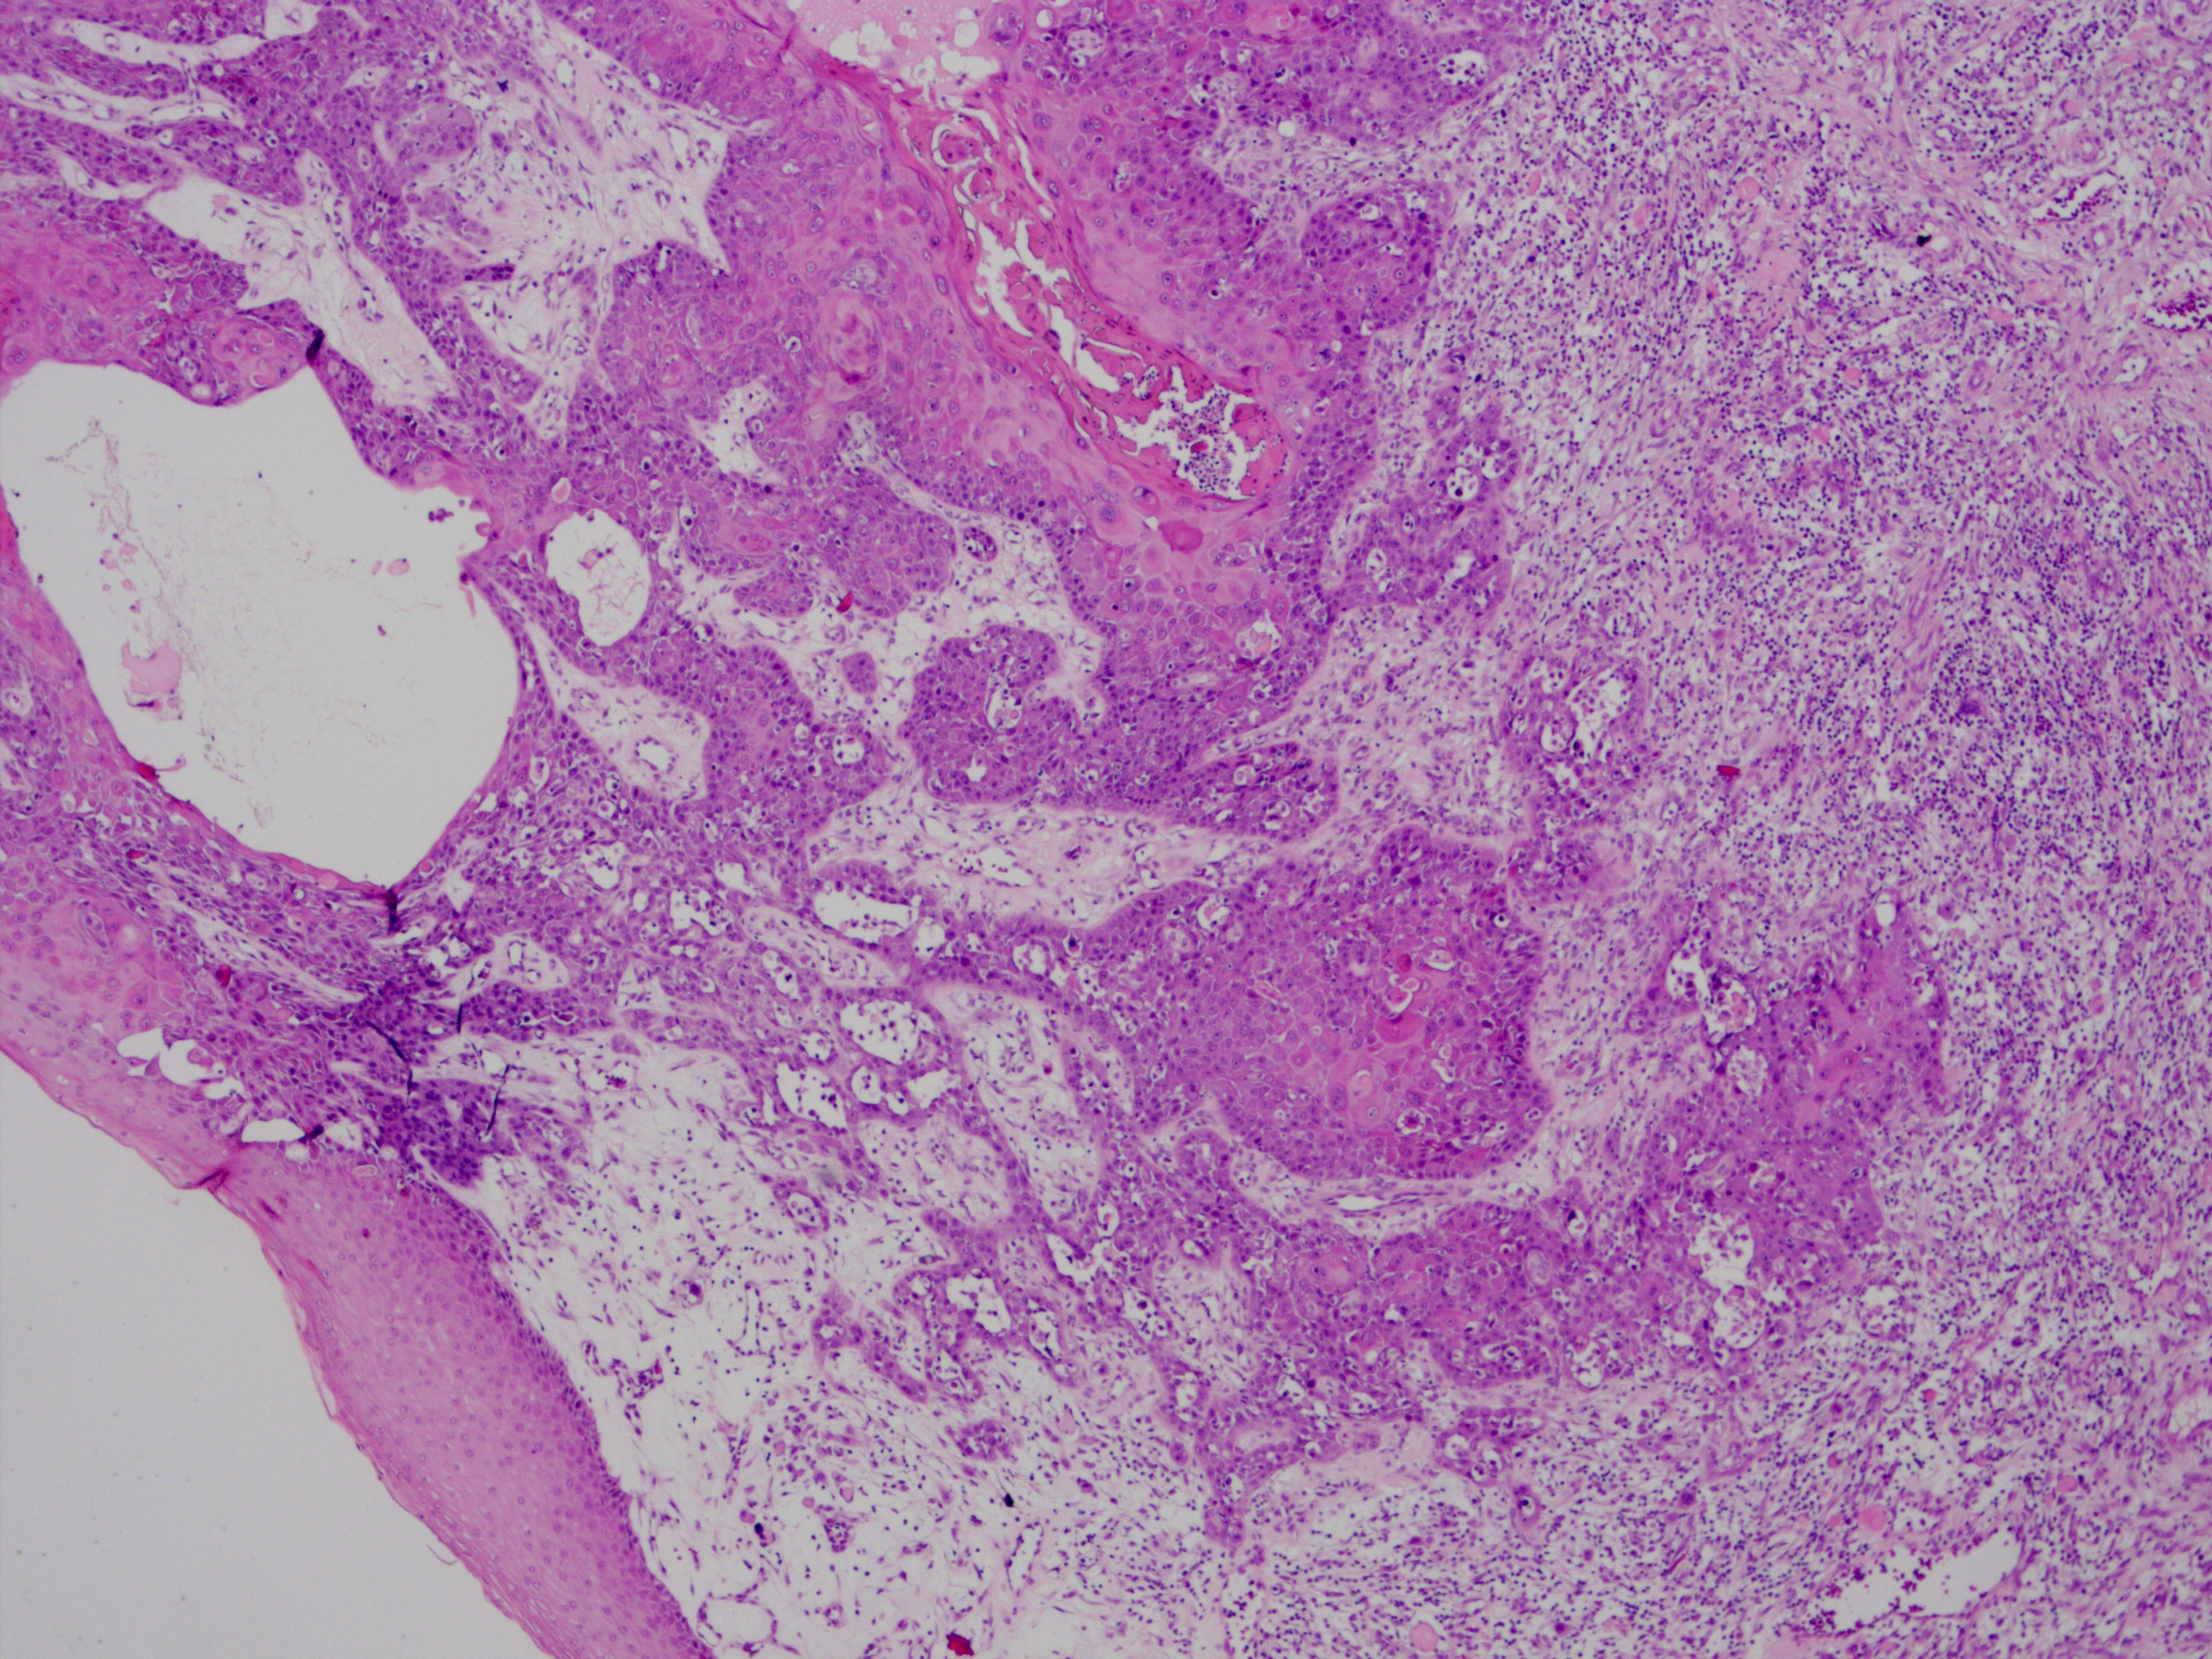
Image 1: H&E stain, 4x objective.
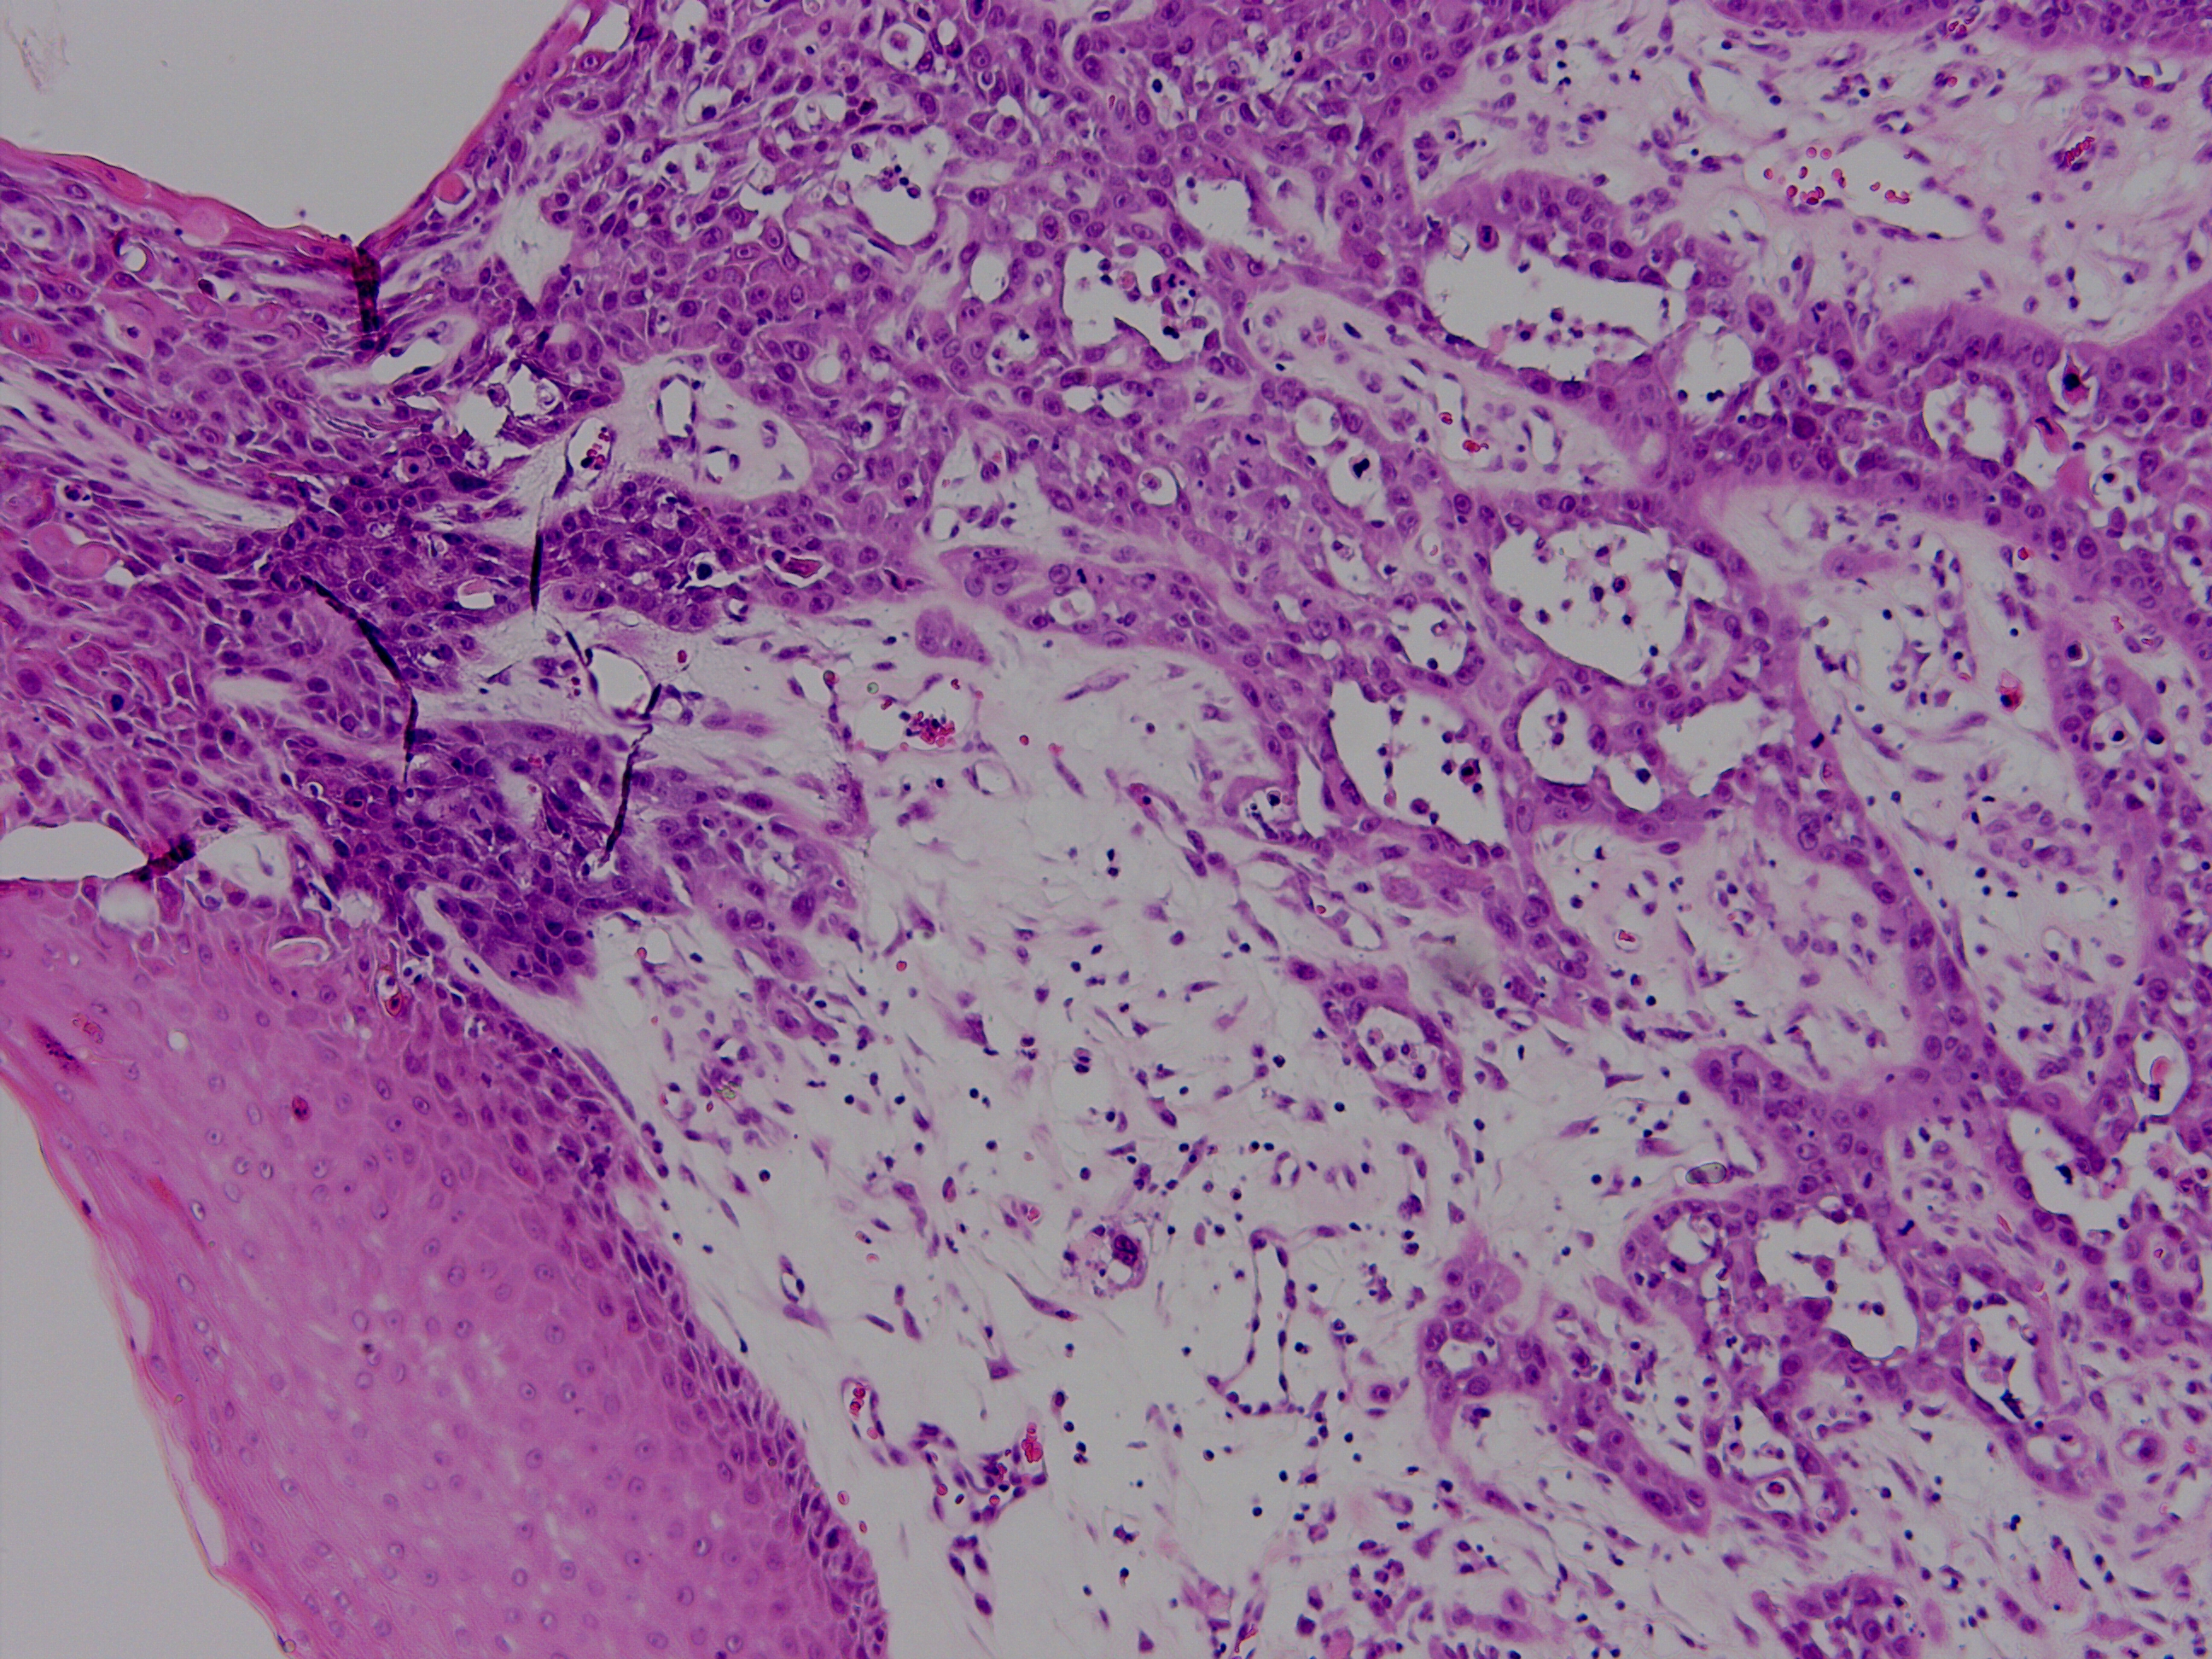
Image 2: H&E stain, 10x objective.
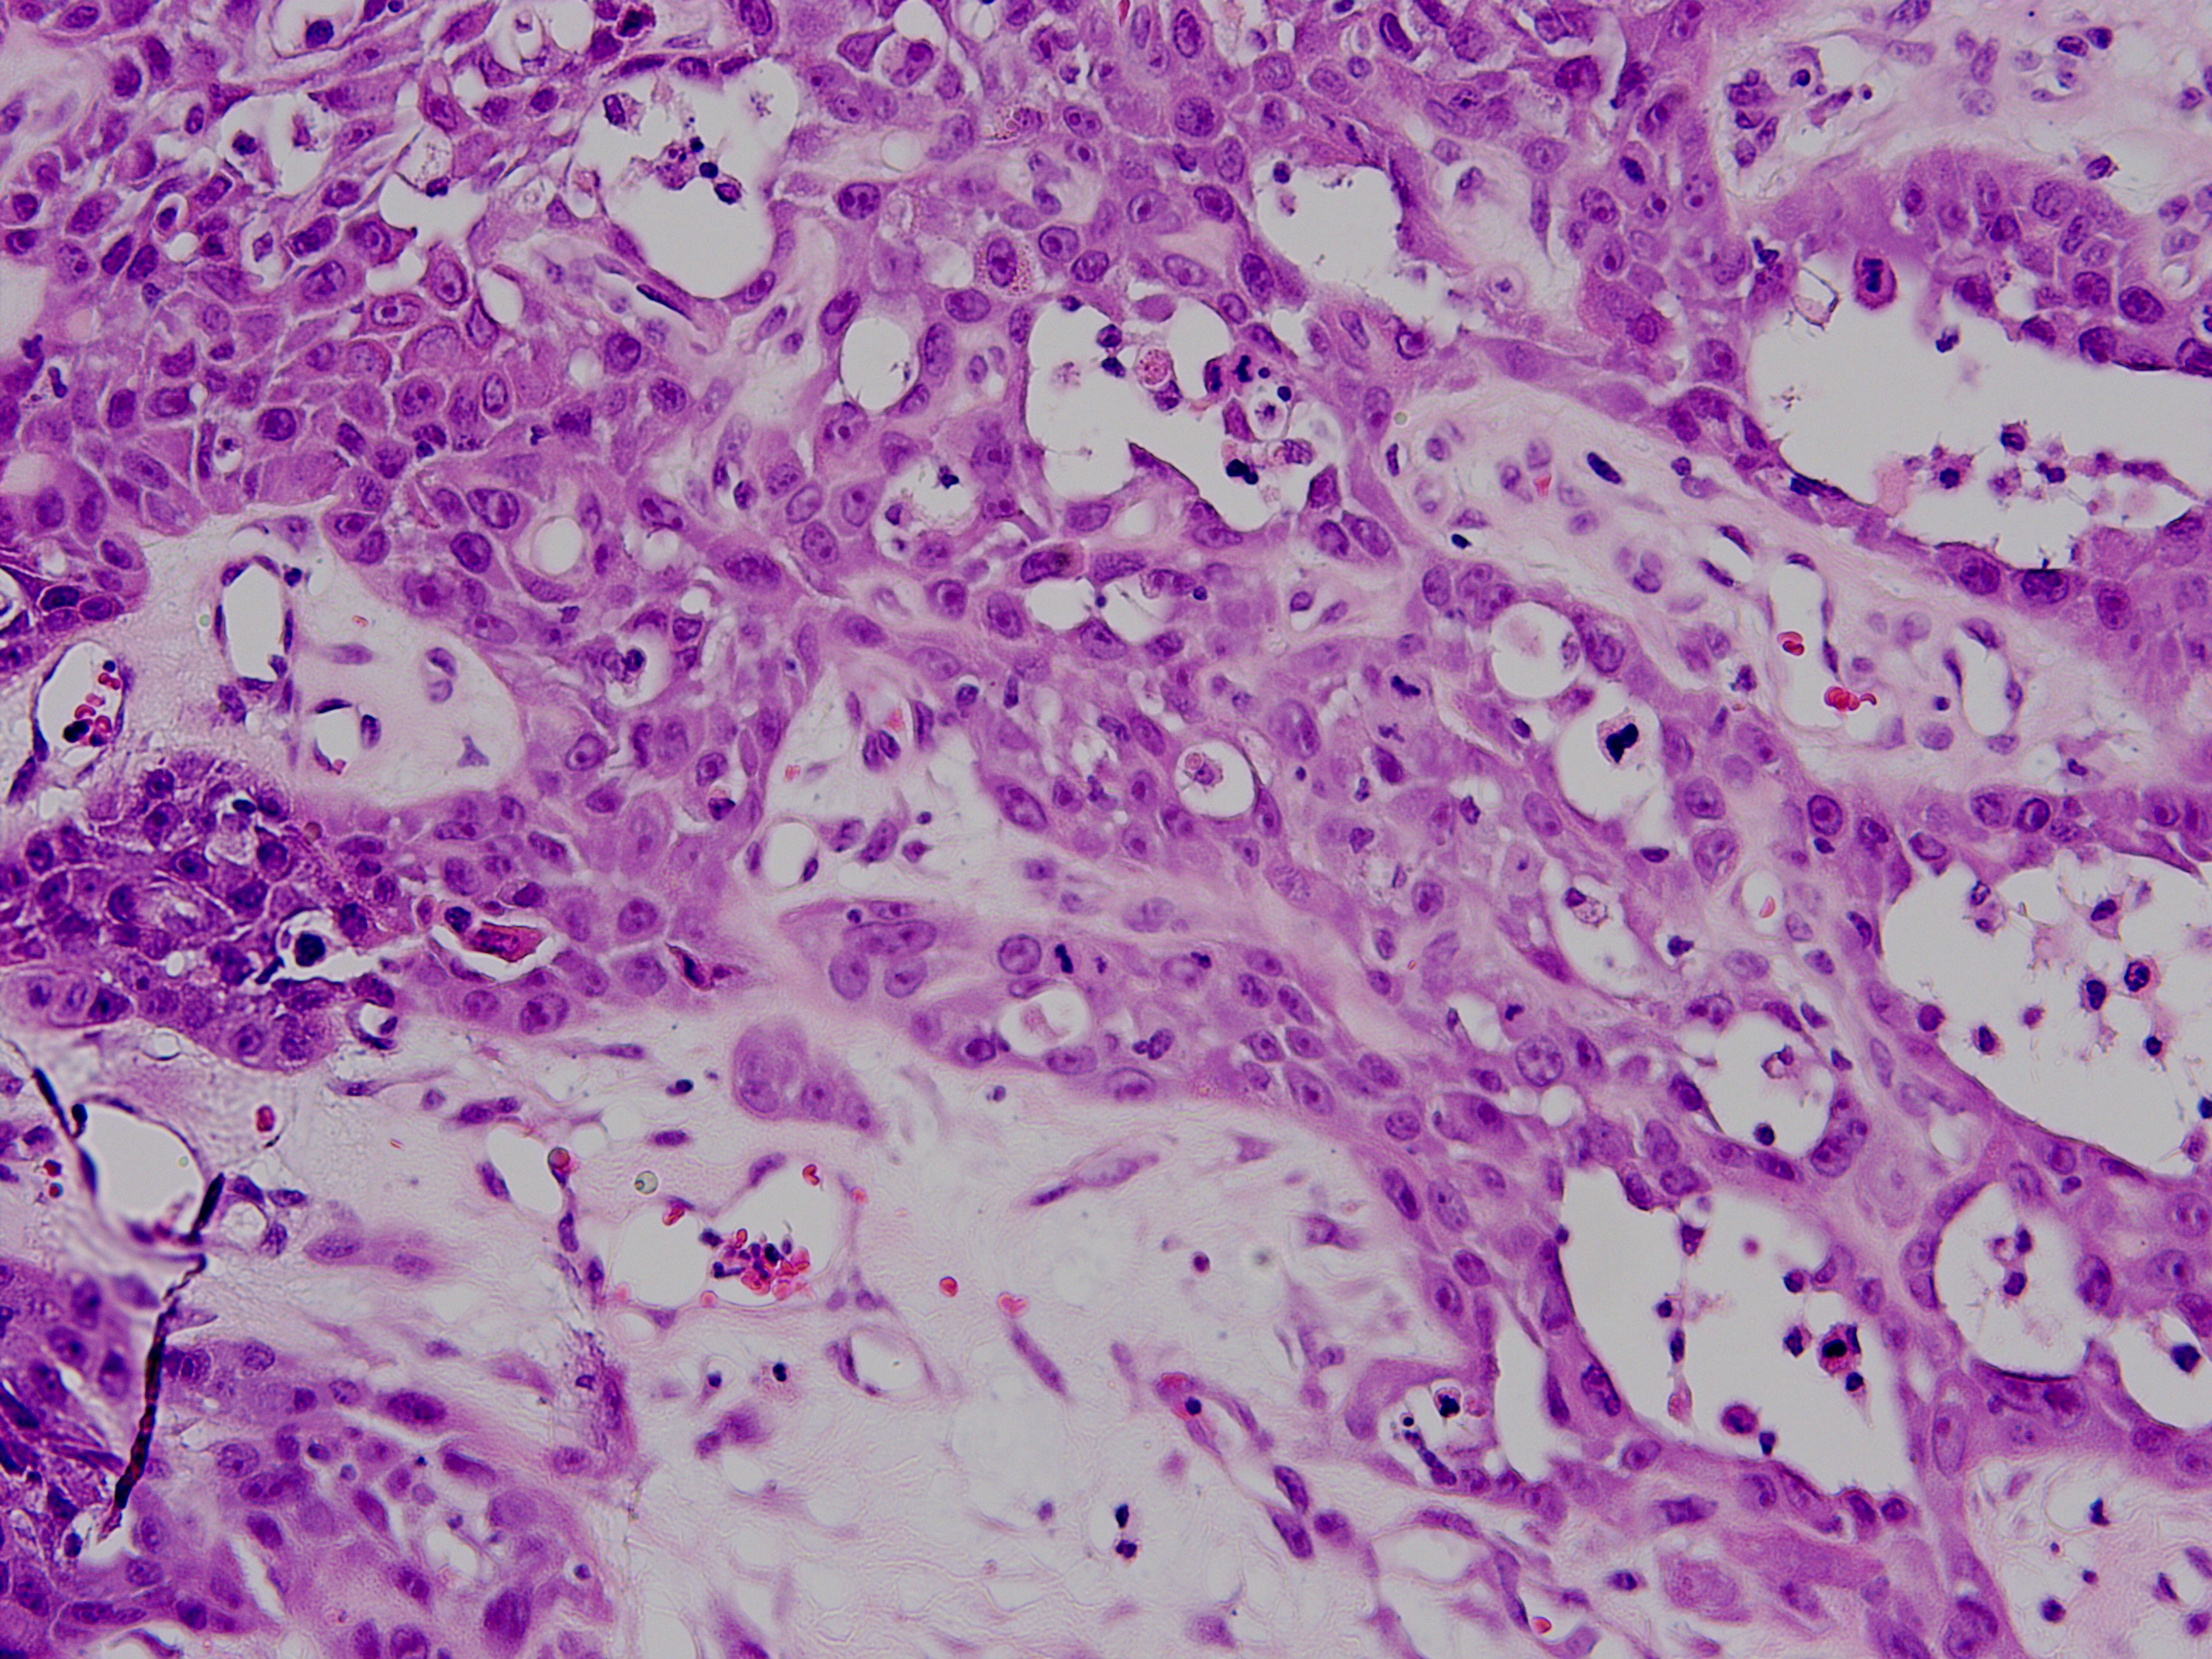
Image 3: H&E stain, 20x objective.
Formalin-fixed, paraffin-embedded tissue from the tongue, stained with H&E; three microscope photos from the tumor.
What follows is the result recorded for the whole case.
Diagnosis: oral squamous cell carcinoma
Differentiation: well differentiated